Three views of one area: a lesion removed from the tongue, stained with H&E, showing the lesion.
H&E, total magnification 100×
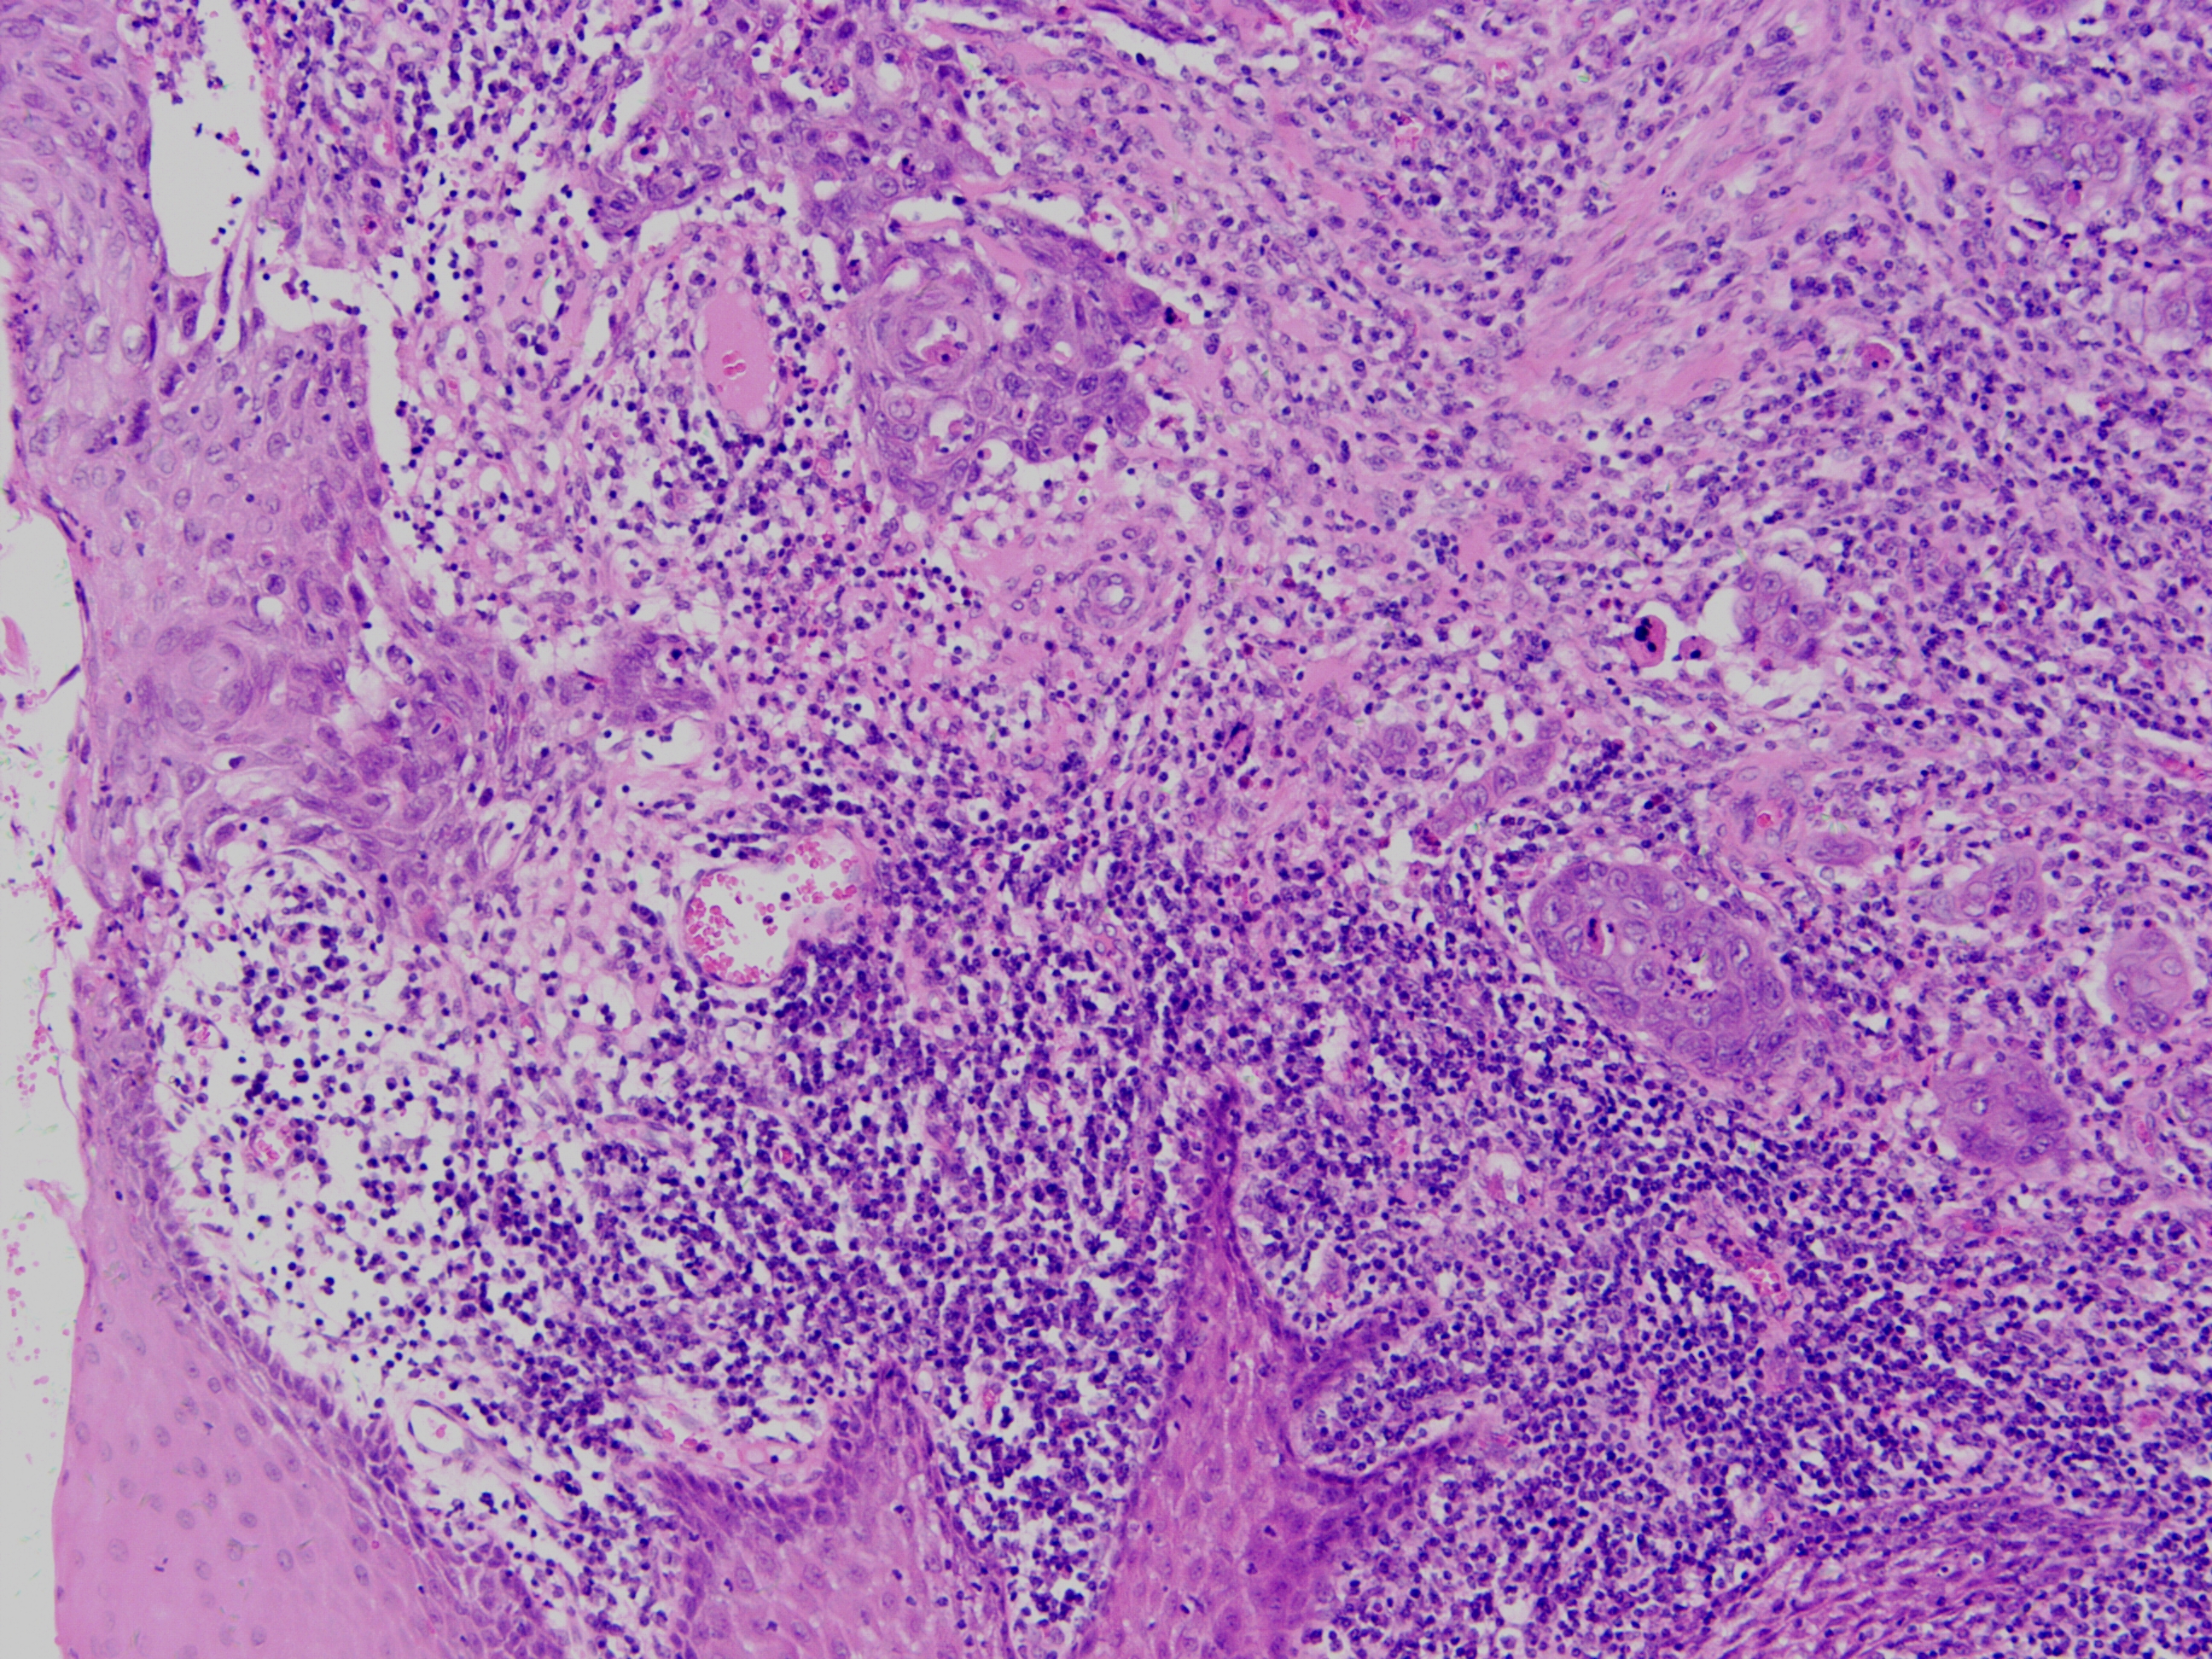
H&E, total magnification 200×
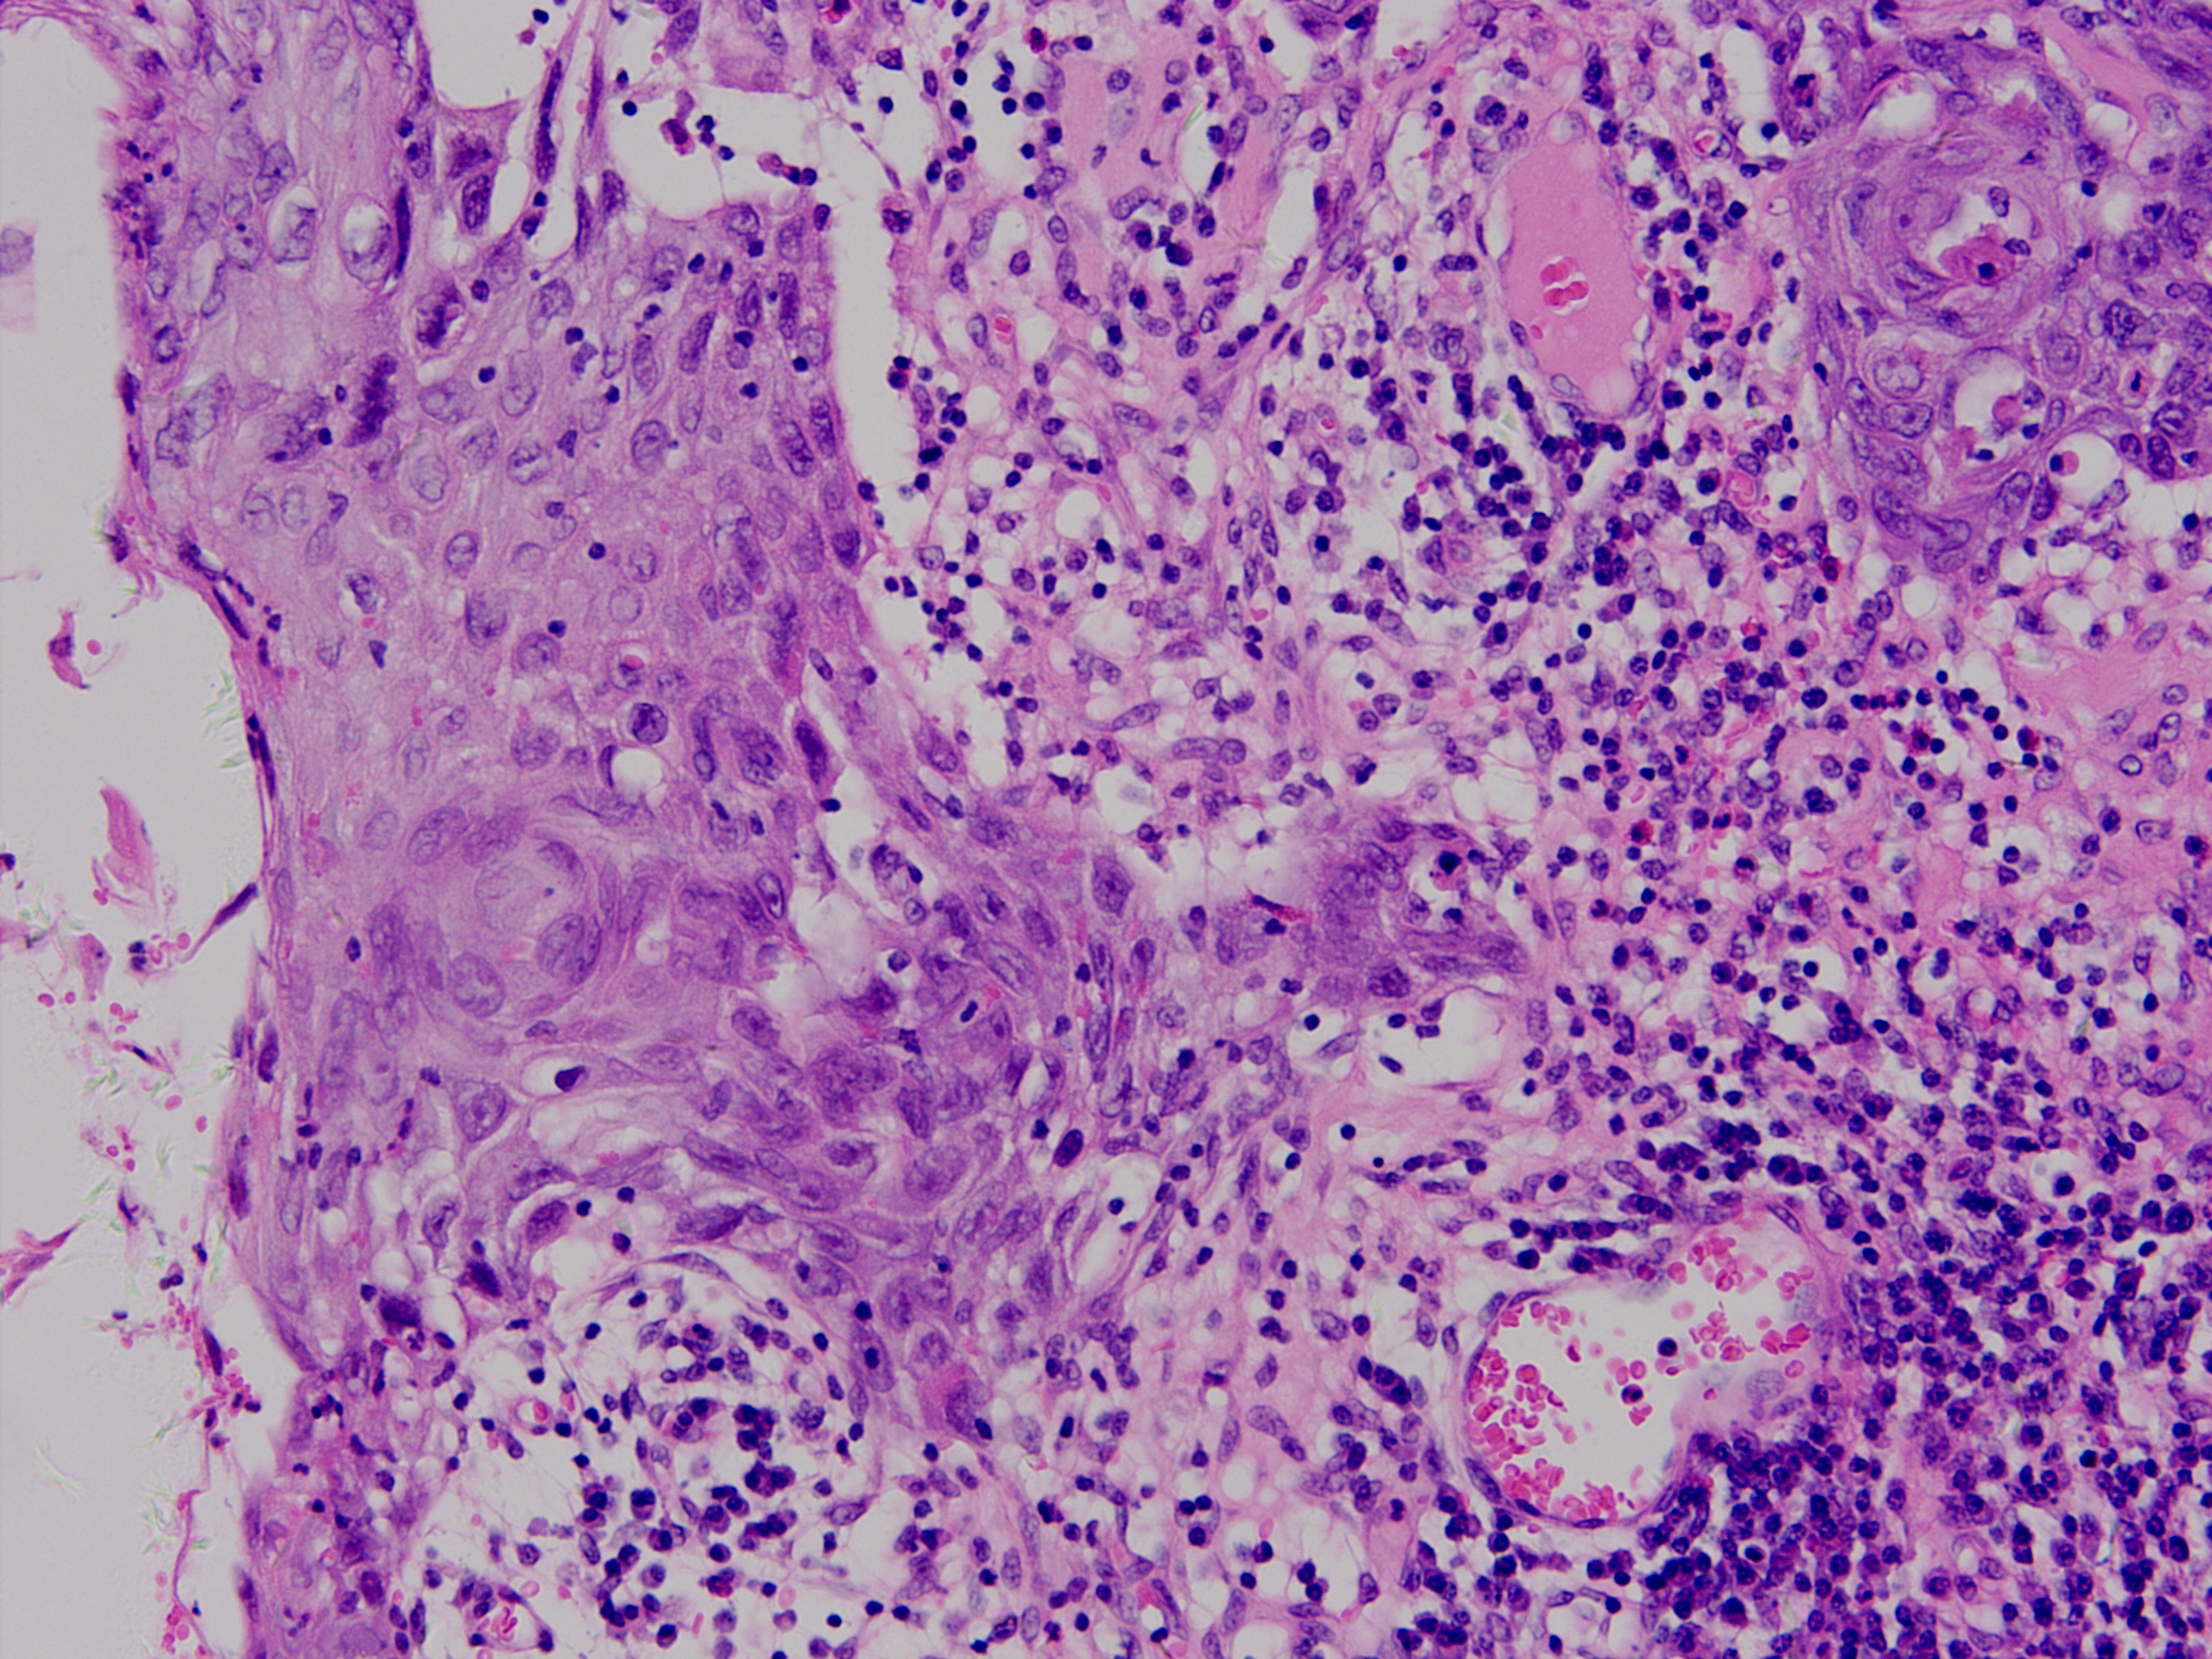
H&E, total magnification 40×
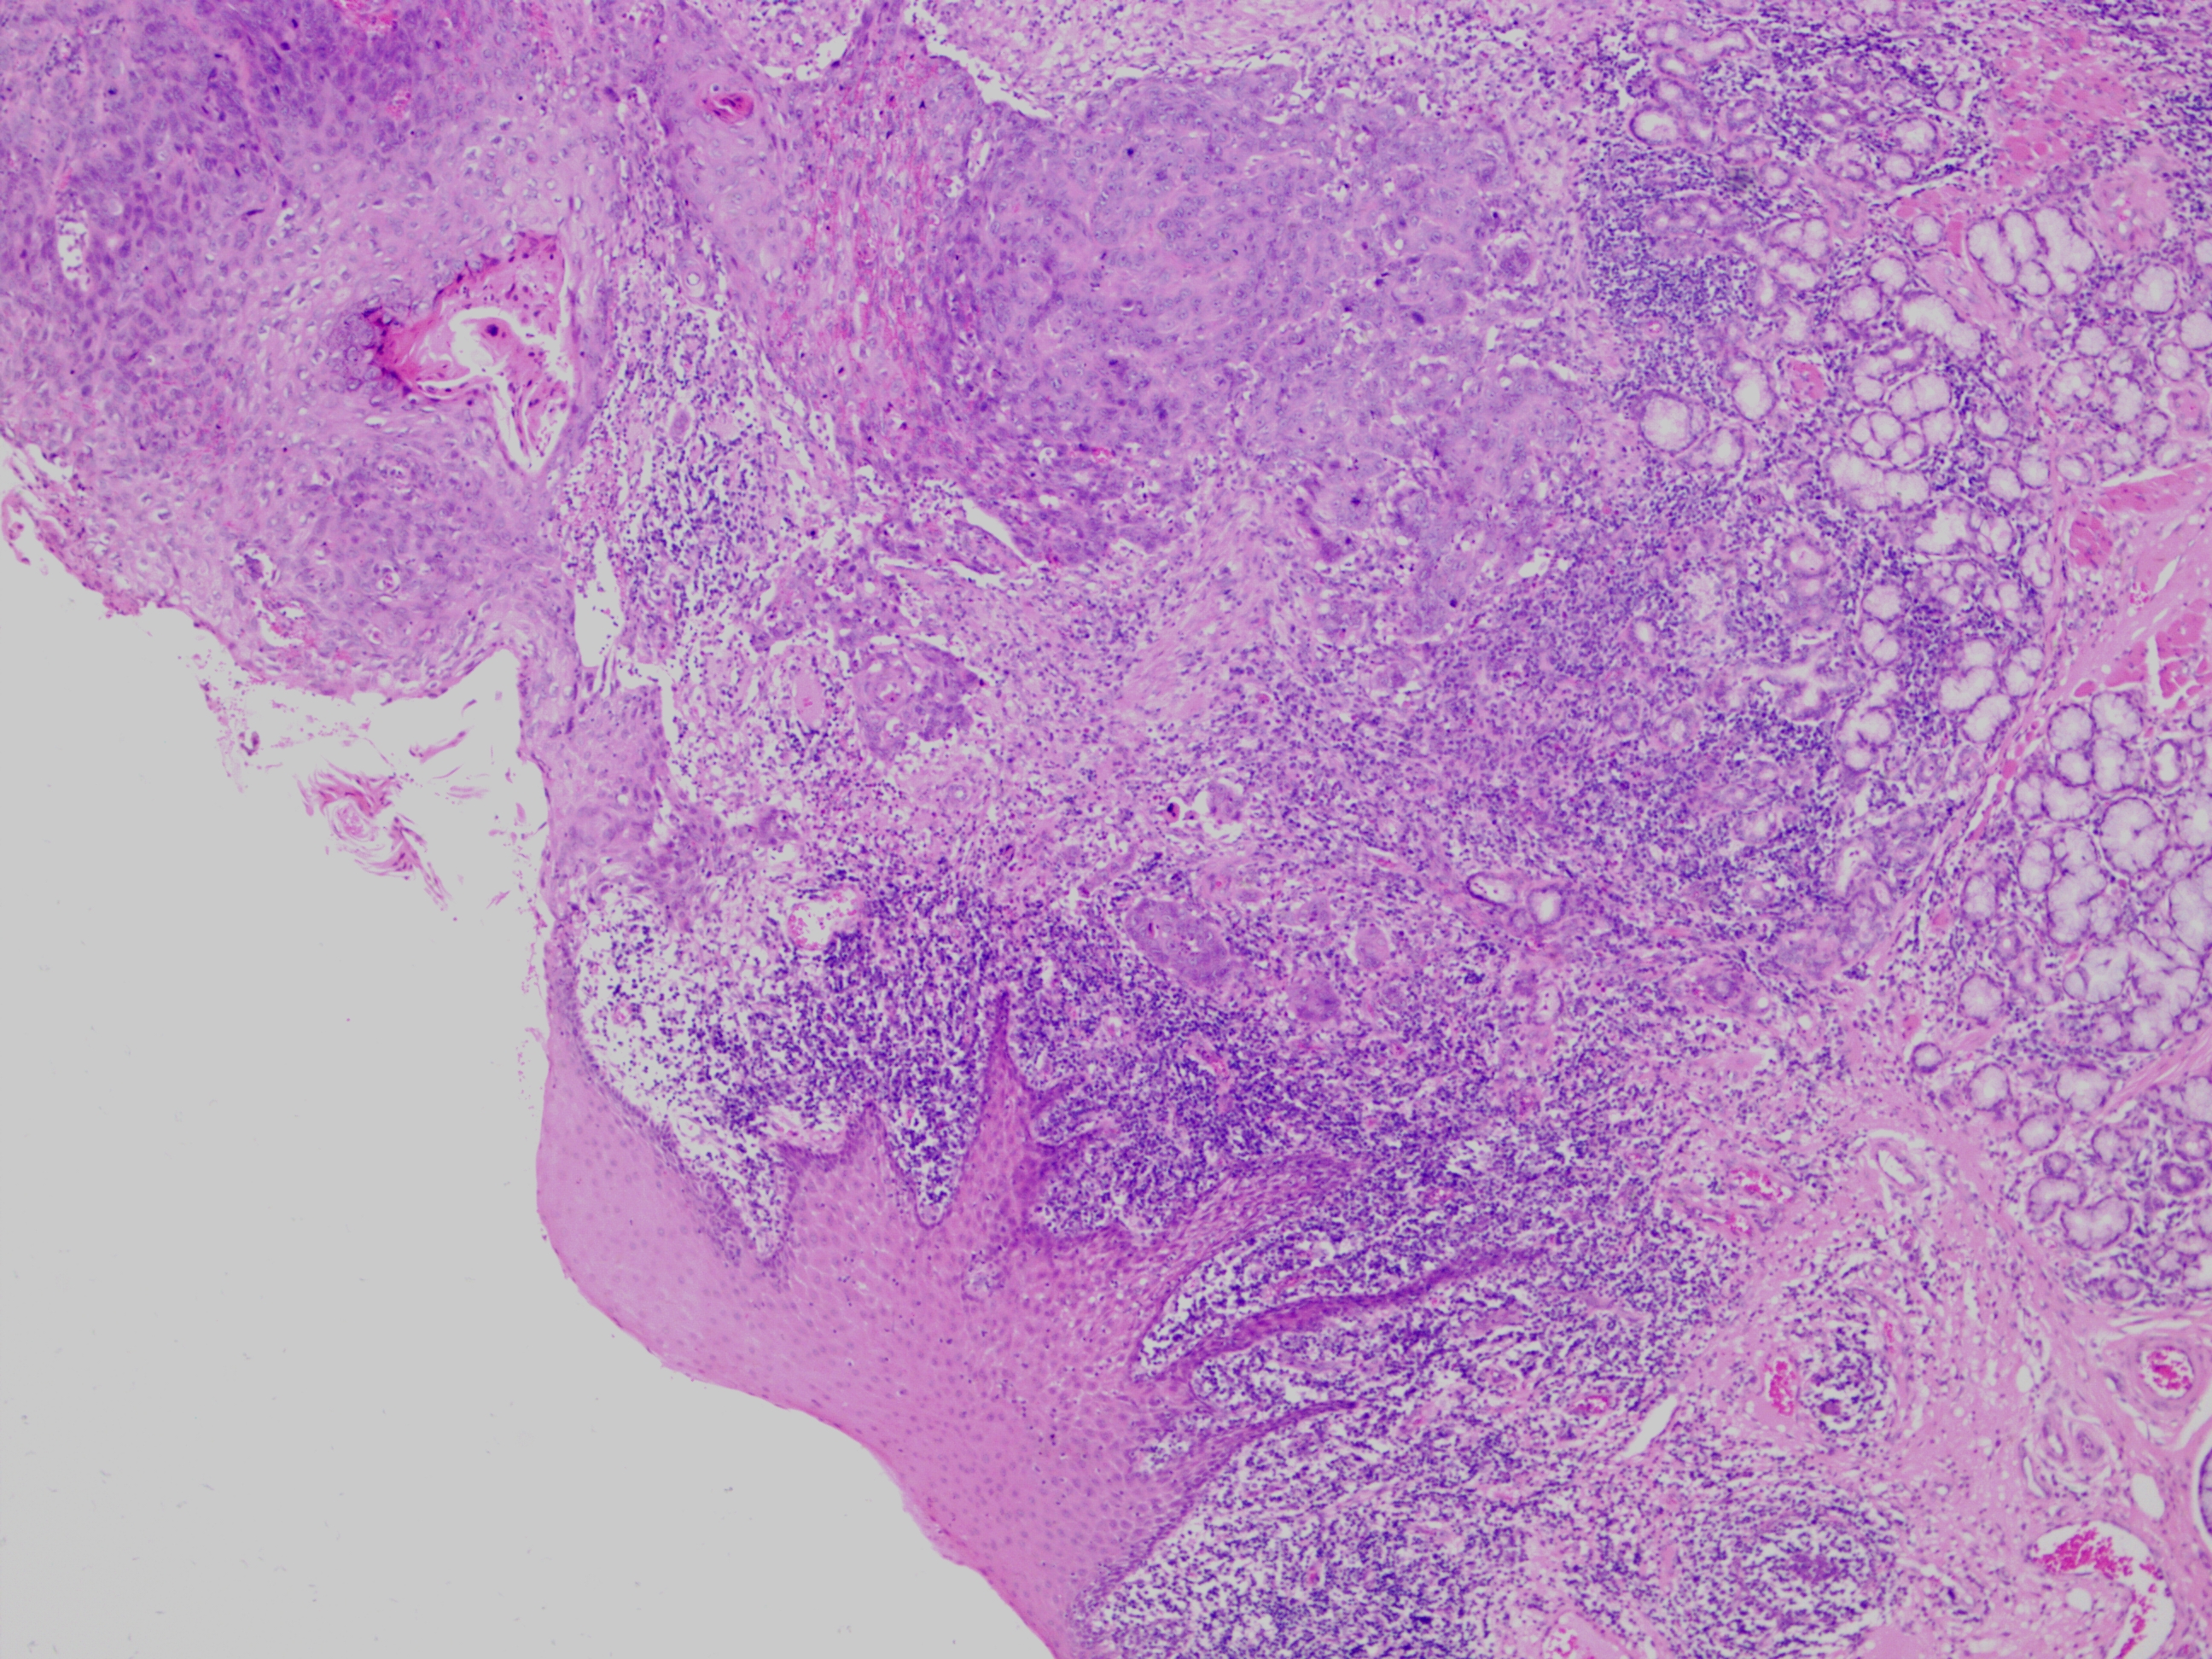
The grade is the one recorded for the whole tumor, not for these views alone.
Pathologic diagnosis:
Oral squamous cell carcinoma, moderately differentiated.